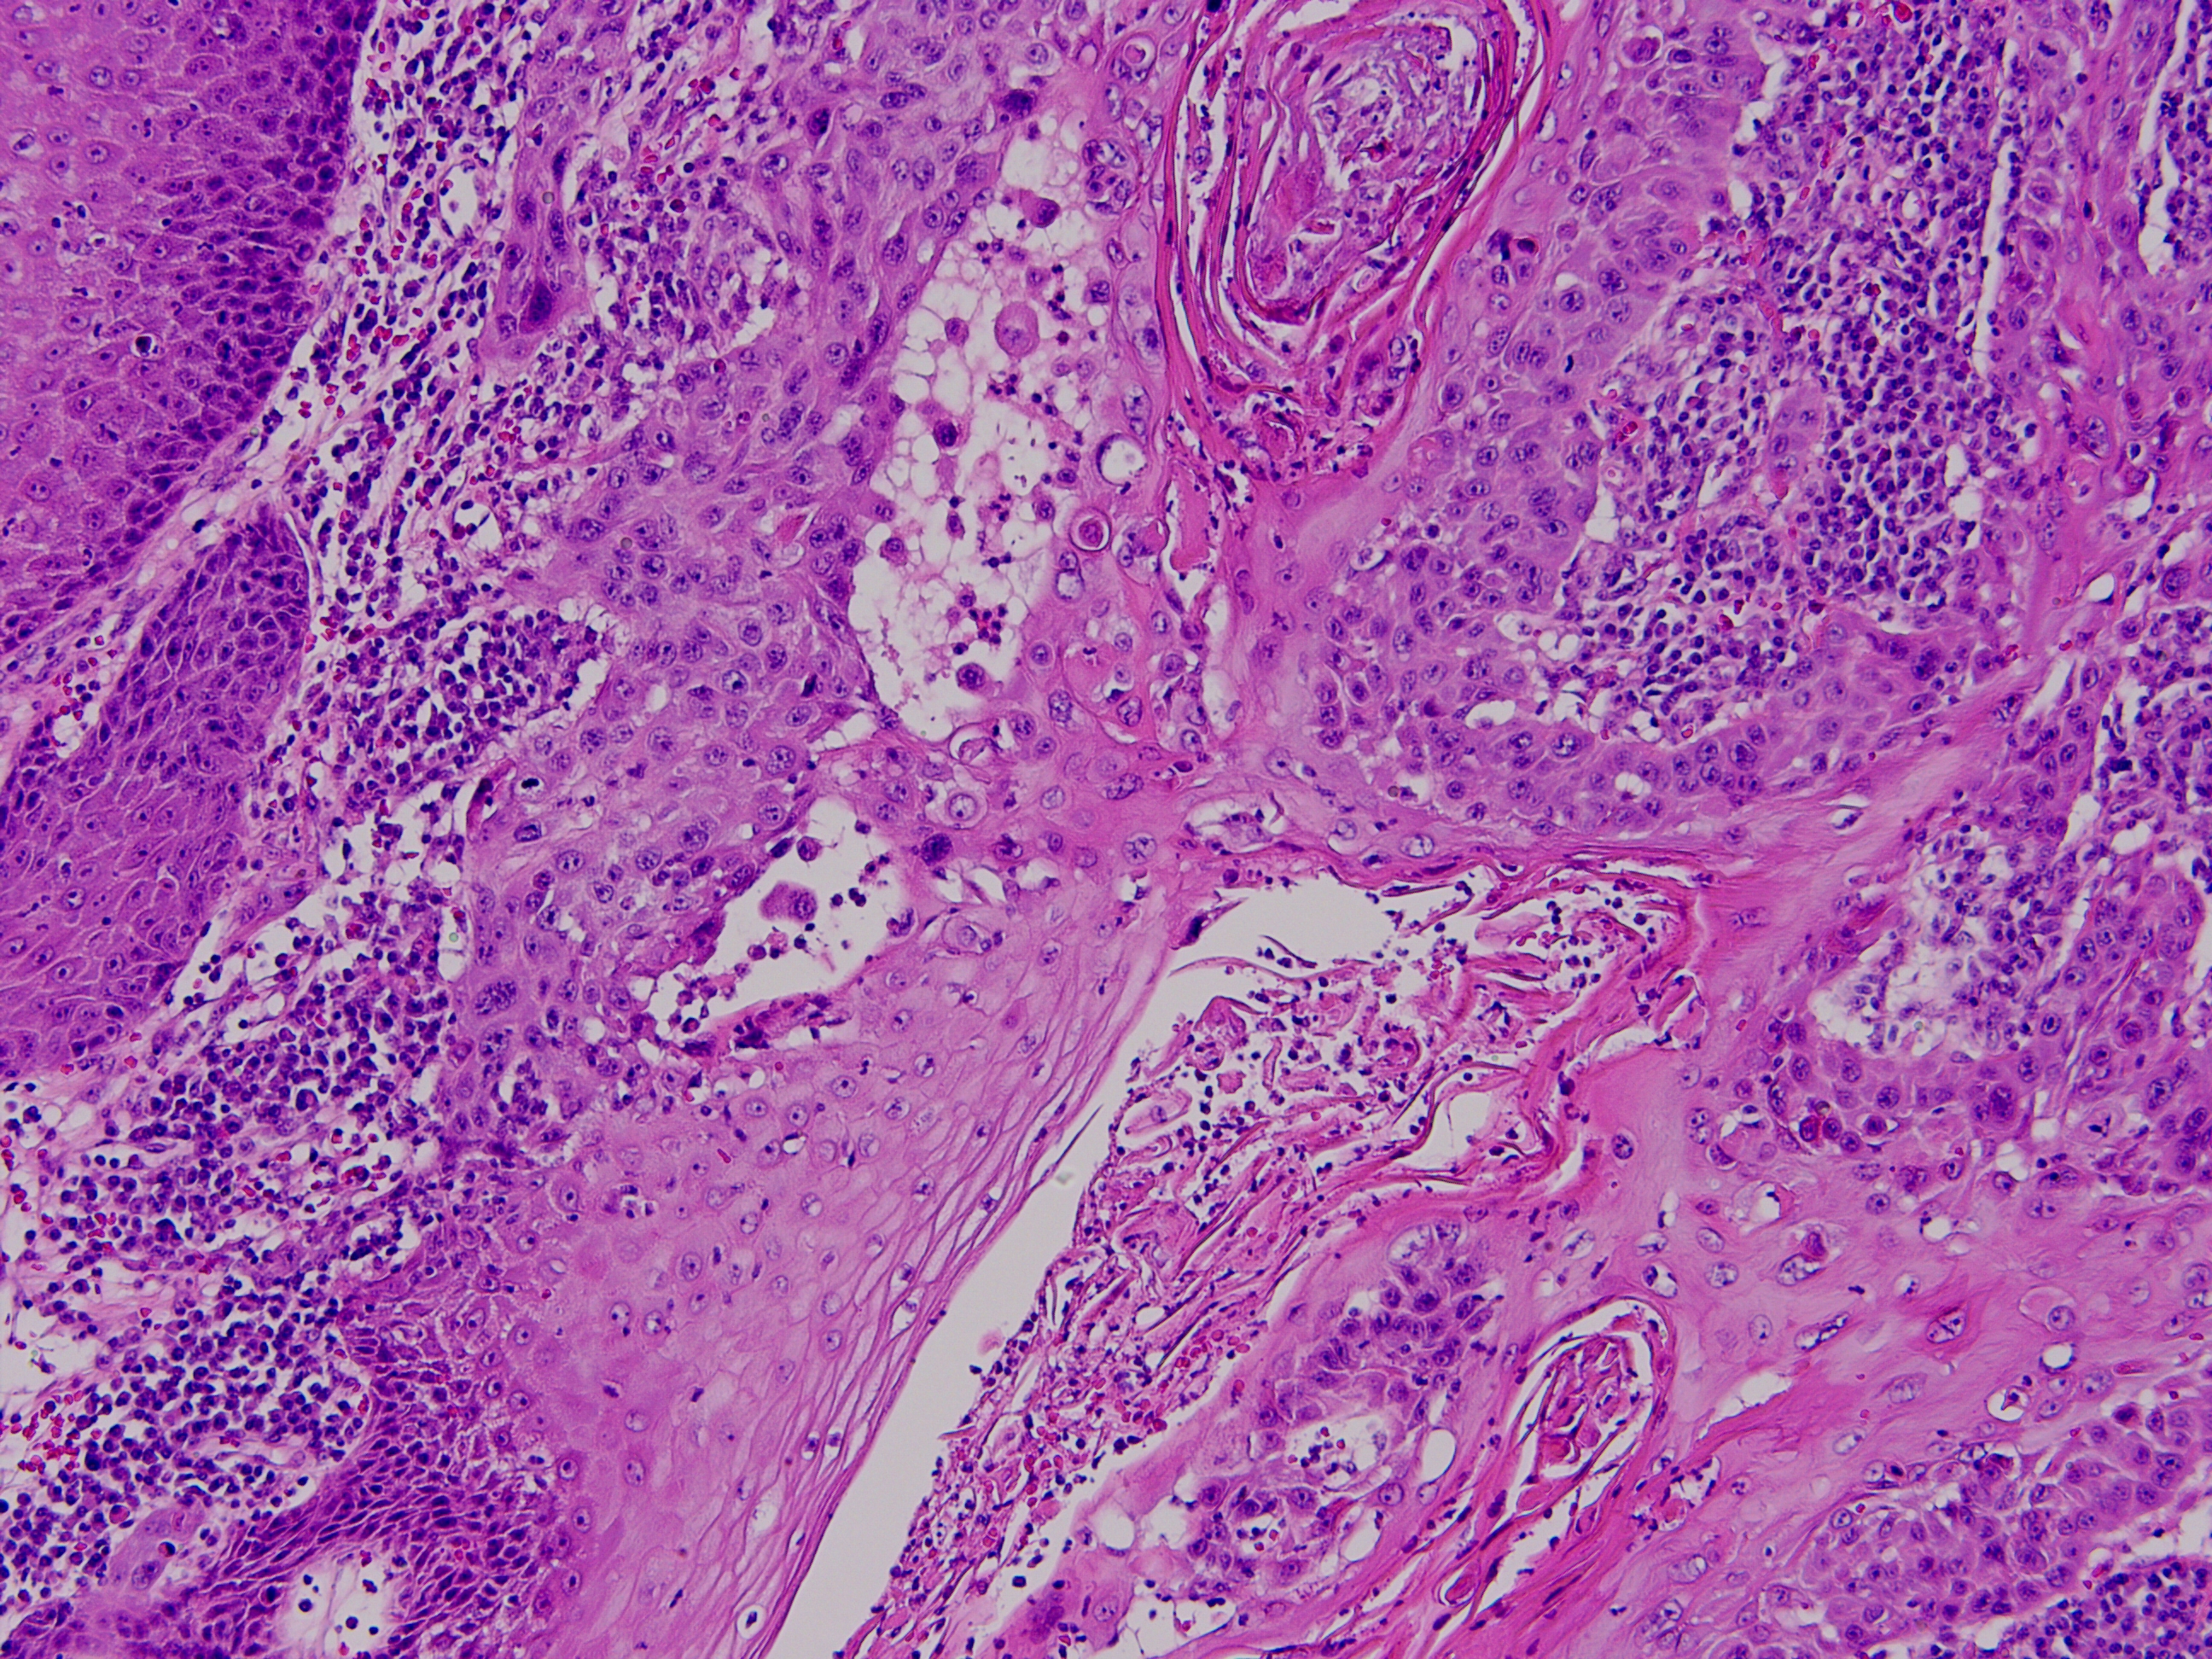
Image 1: H&E stain, original magnification ×100.
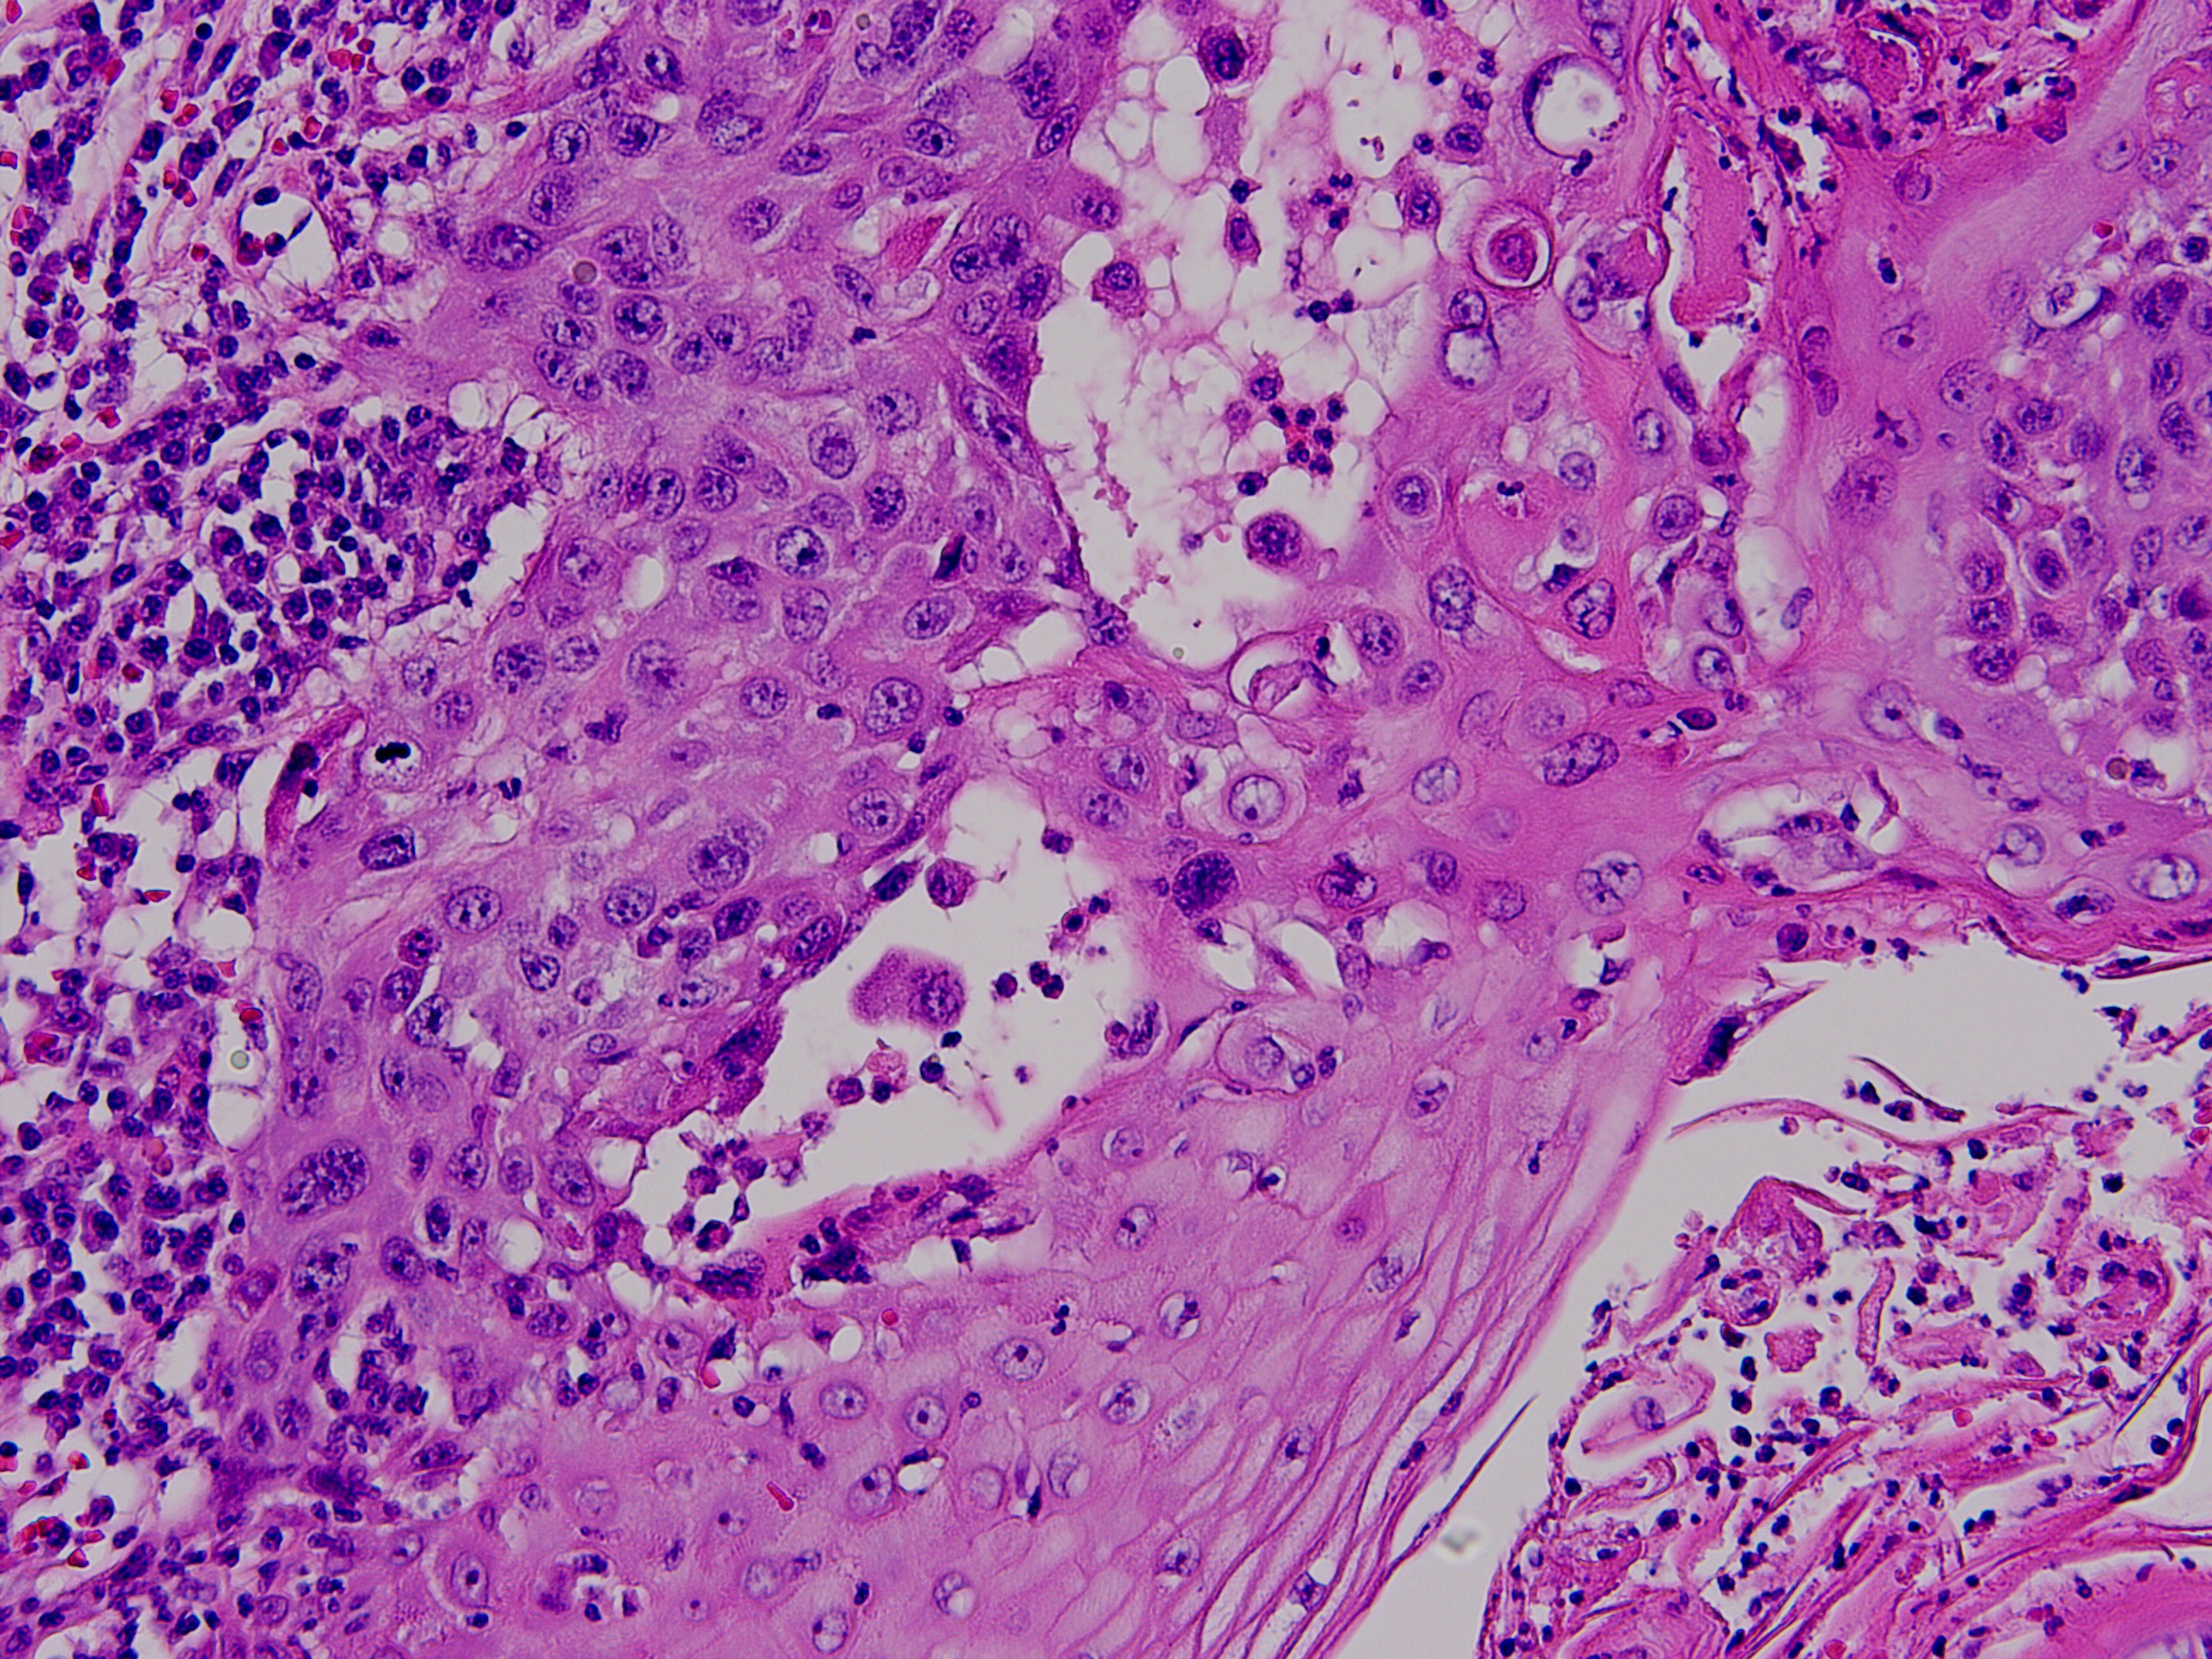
Image 2: H&E stain, original magnification ×200.
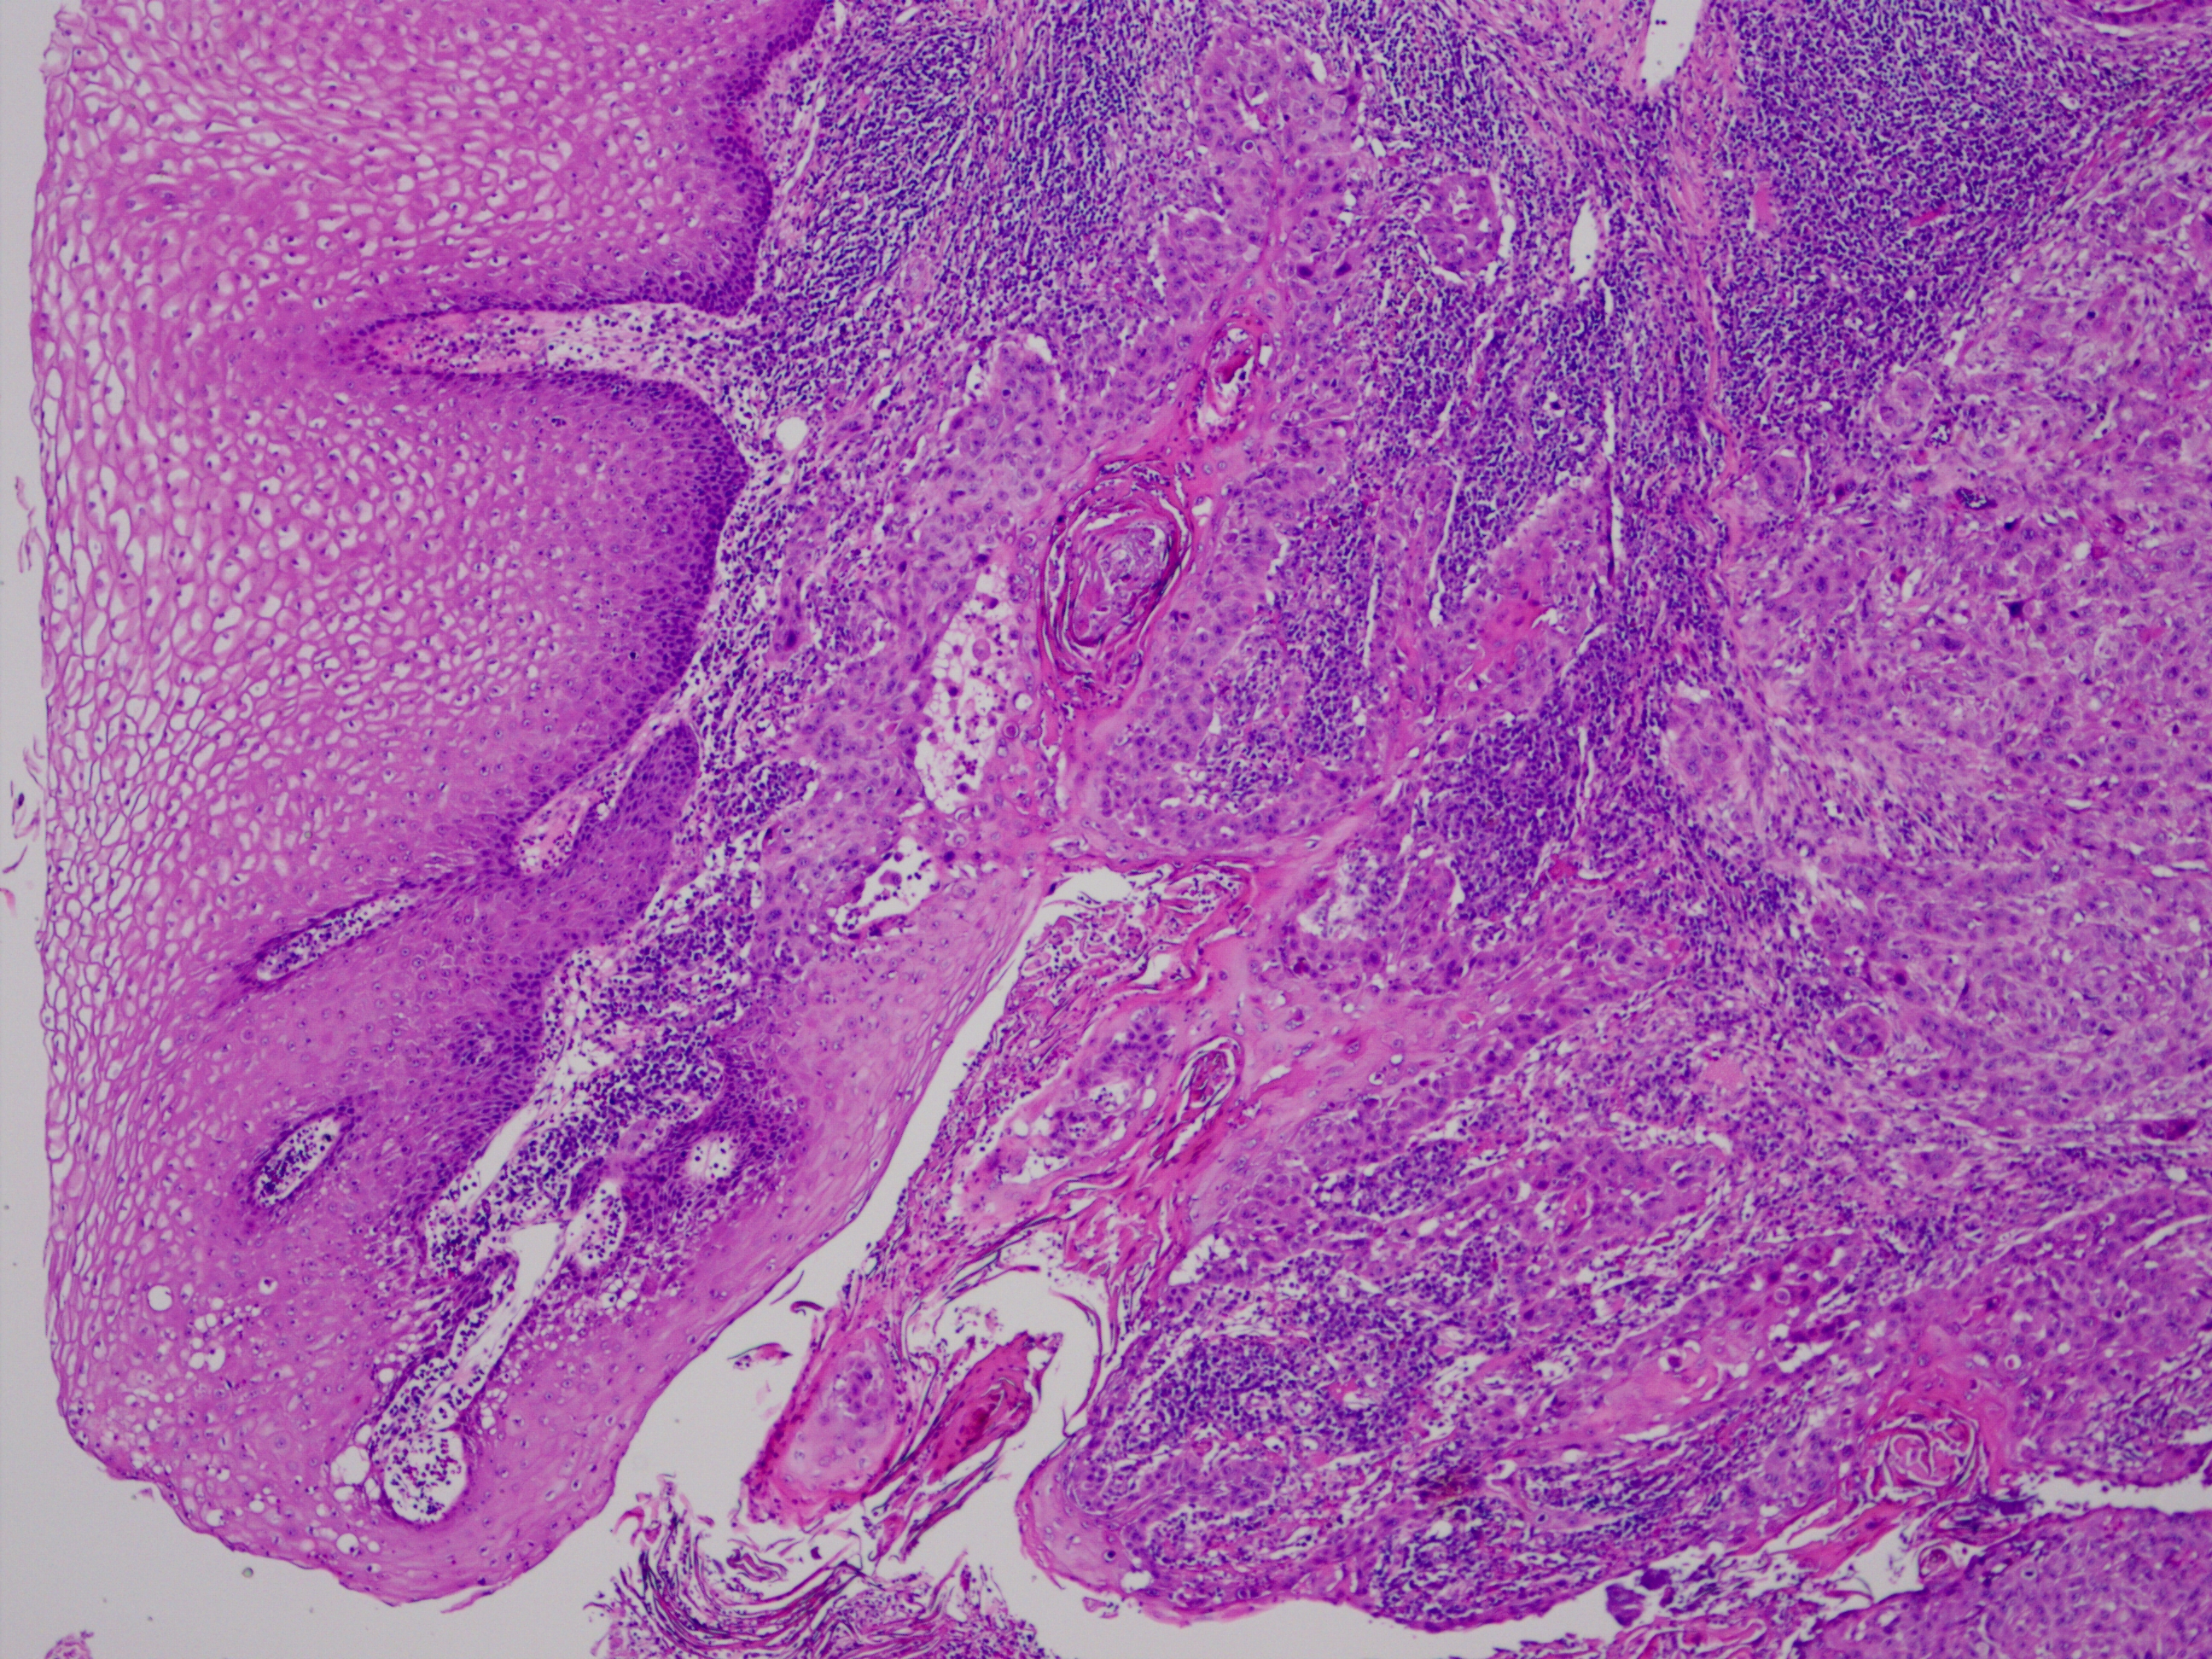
Image 3: H&E stain, original magnification ×40.
H&E section from the tongue showing the lesion.
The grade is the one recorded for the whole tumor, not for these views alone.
The diagnosis is moderately differentiated squamous cell carcinoma (G2).